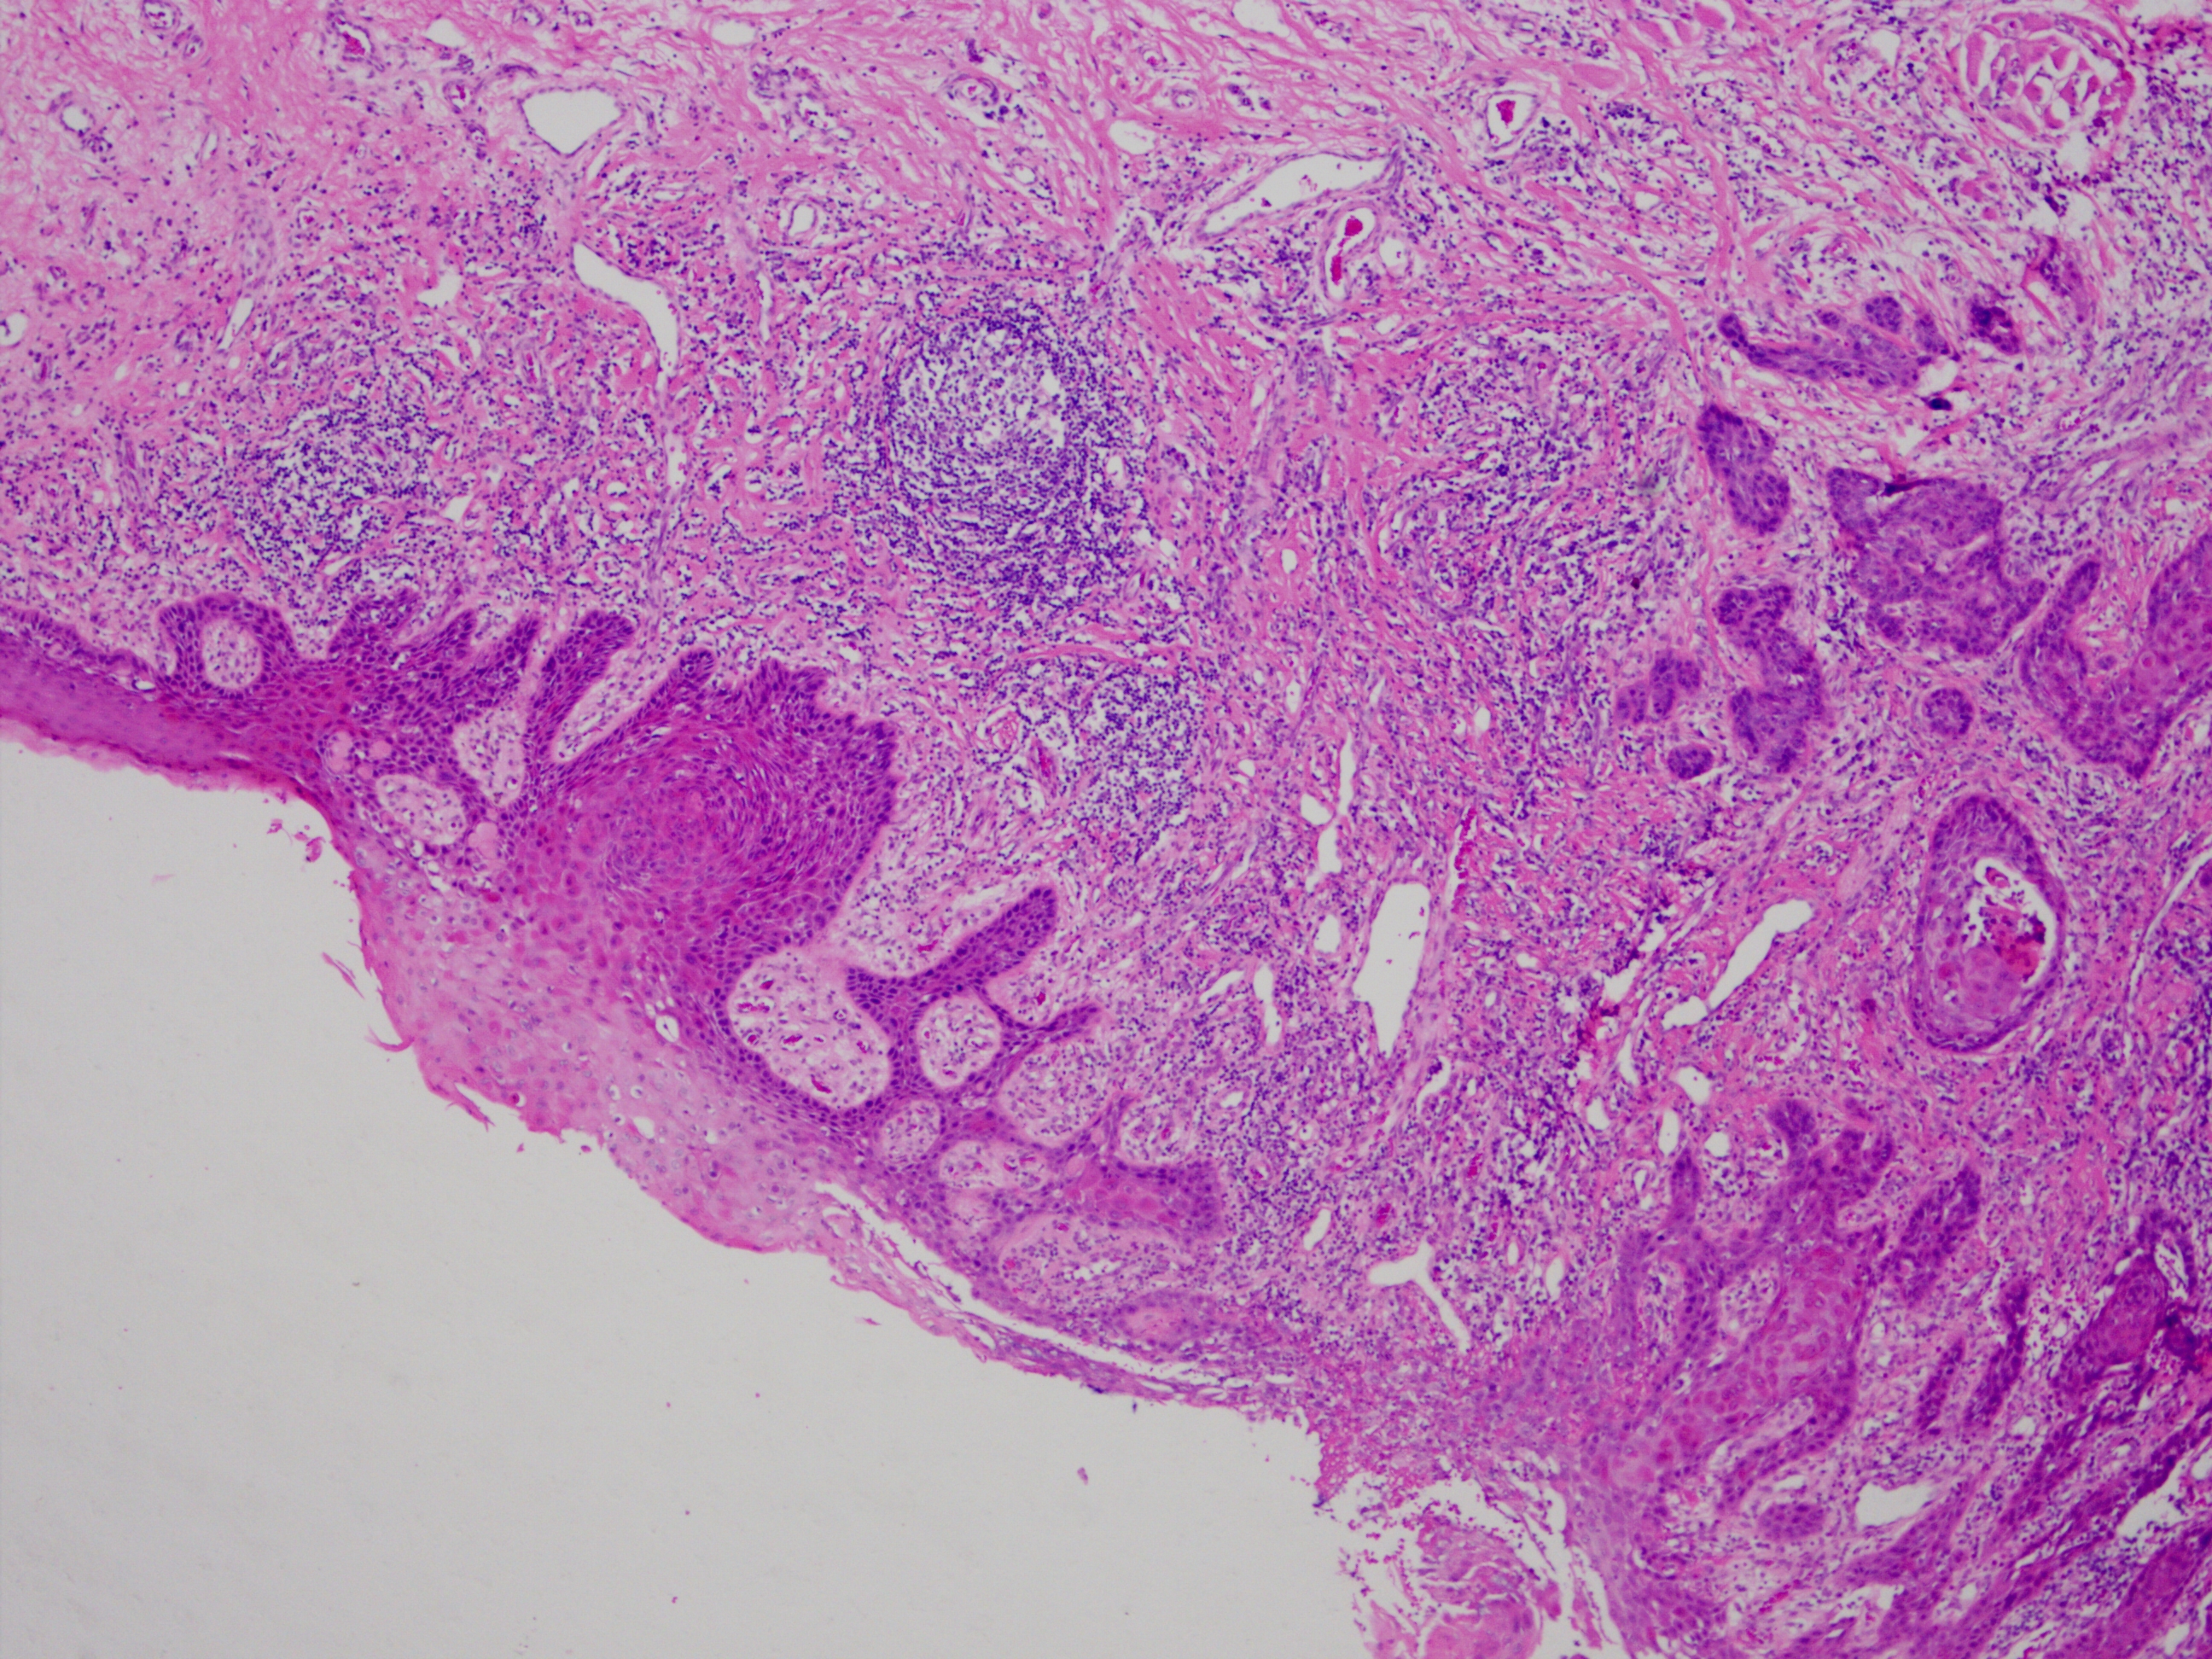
(H&E, 4× objective)
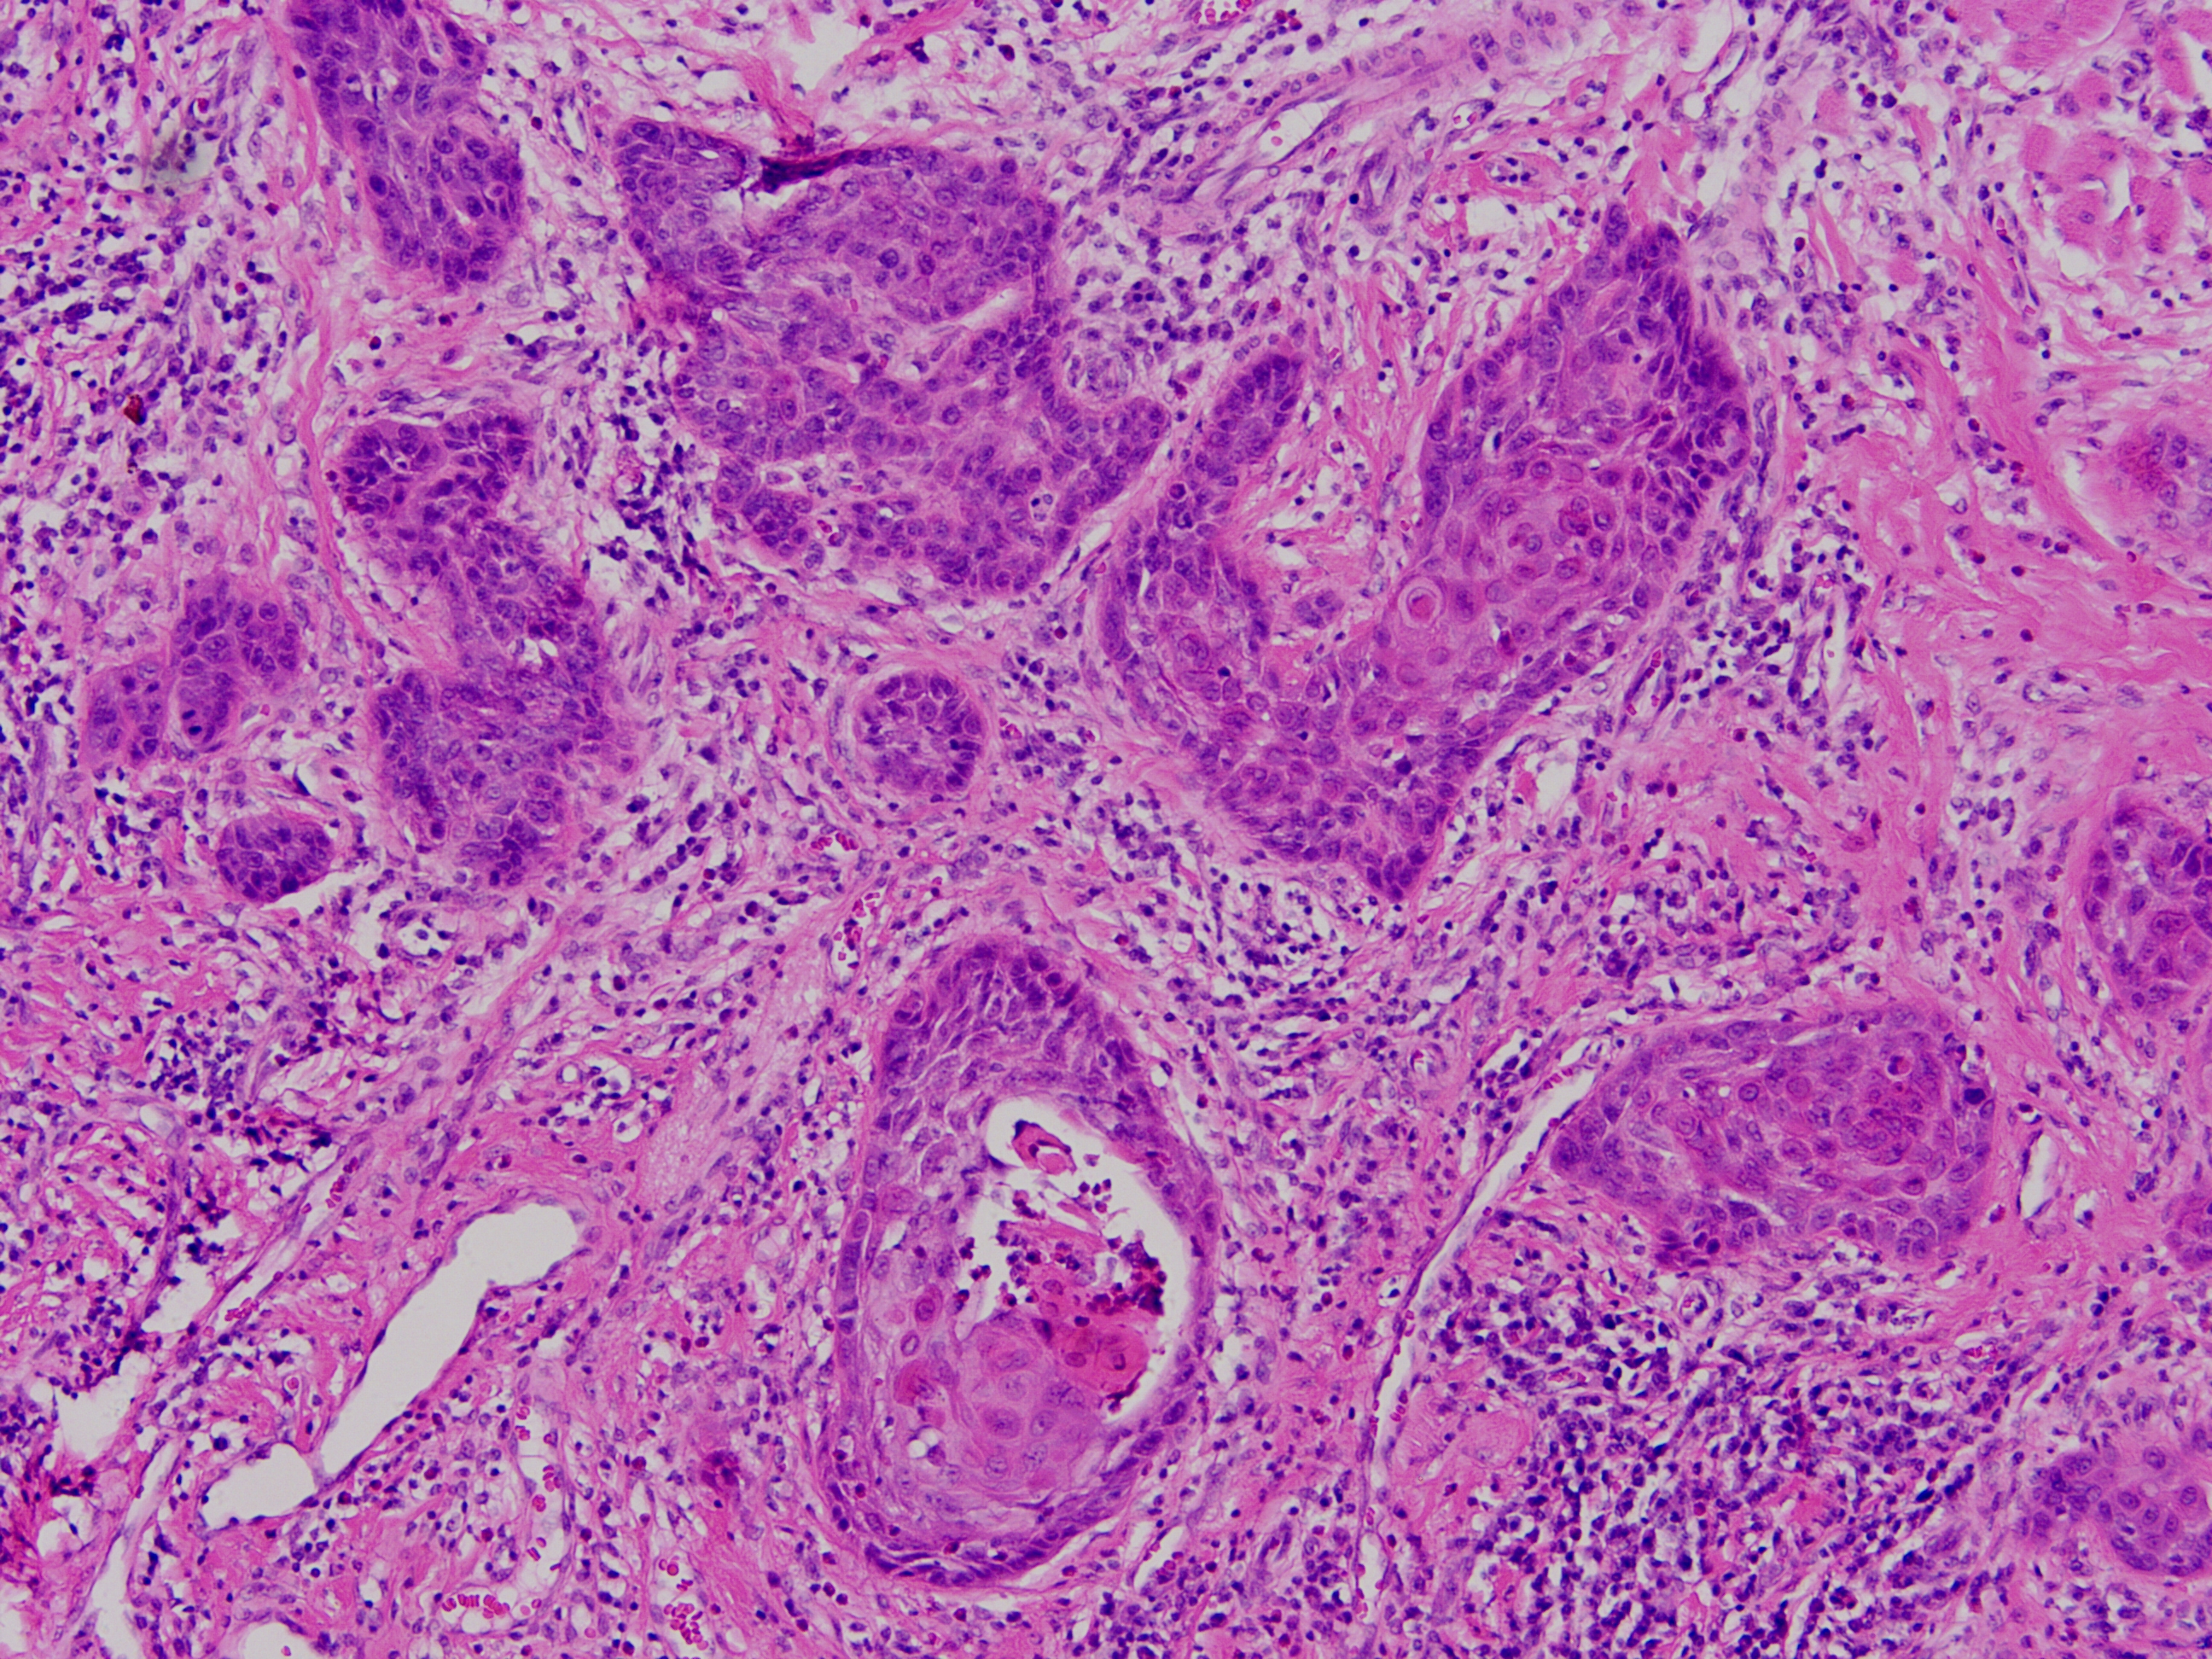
(H&E, 10× objective)
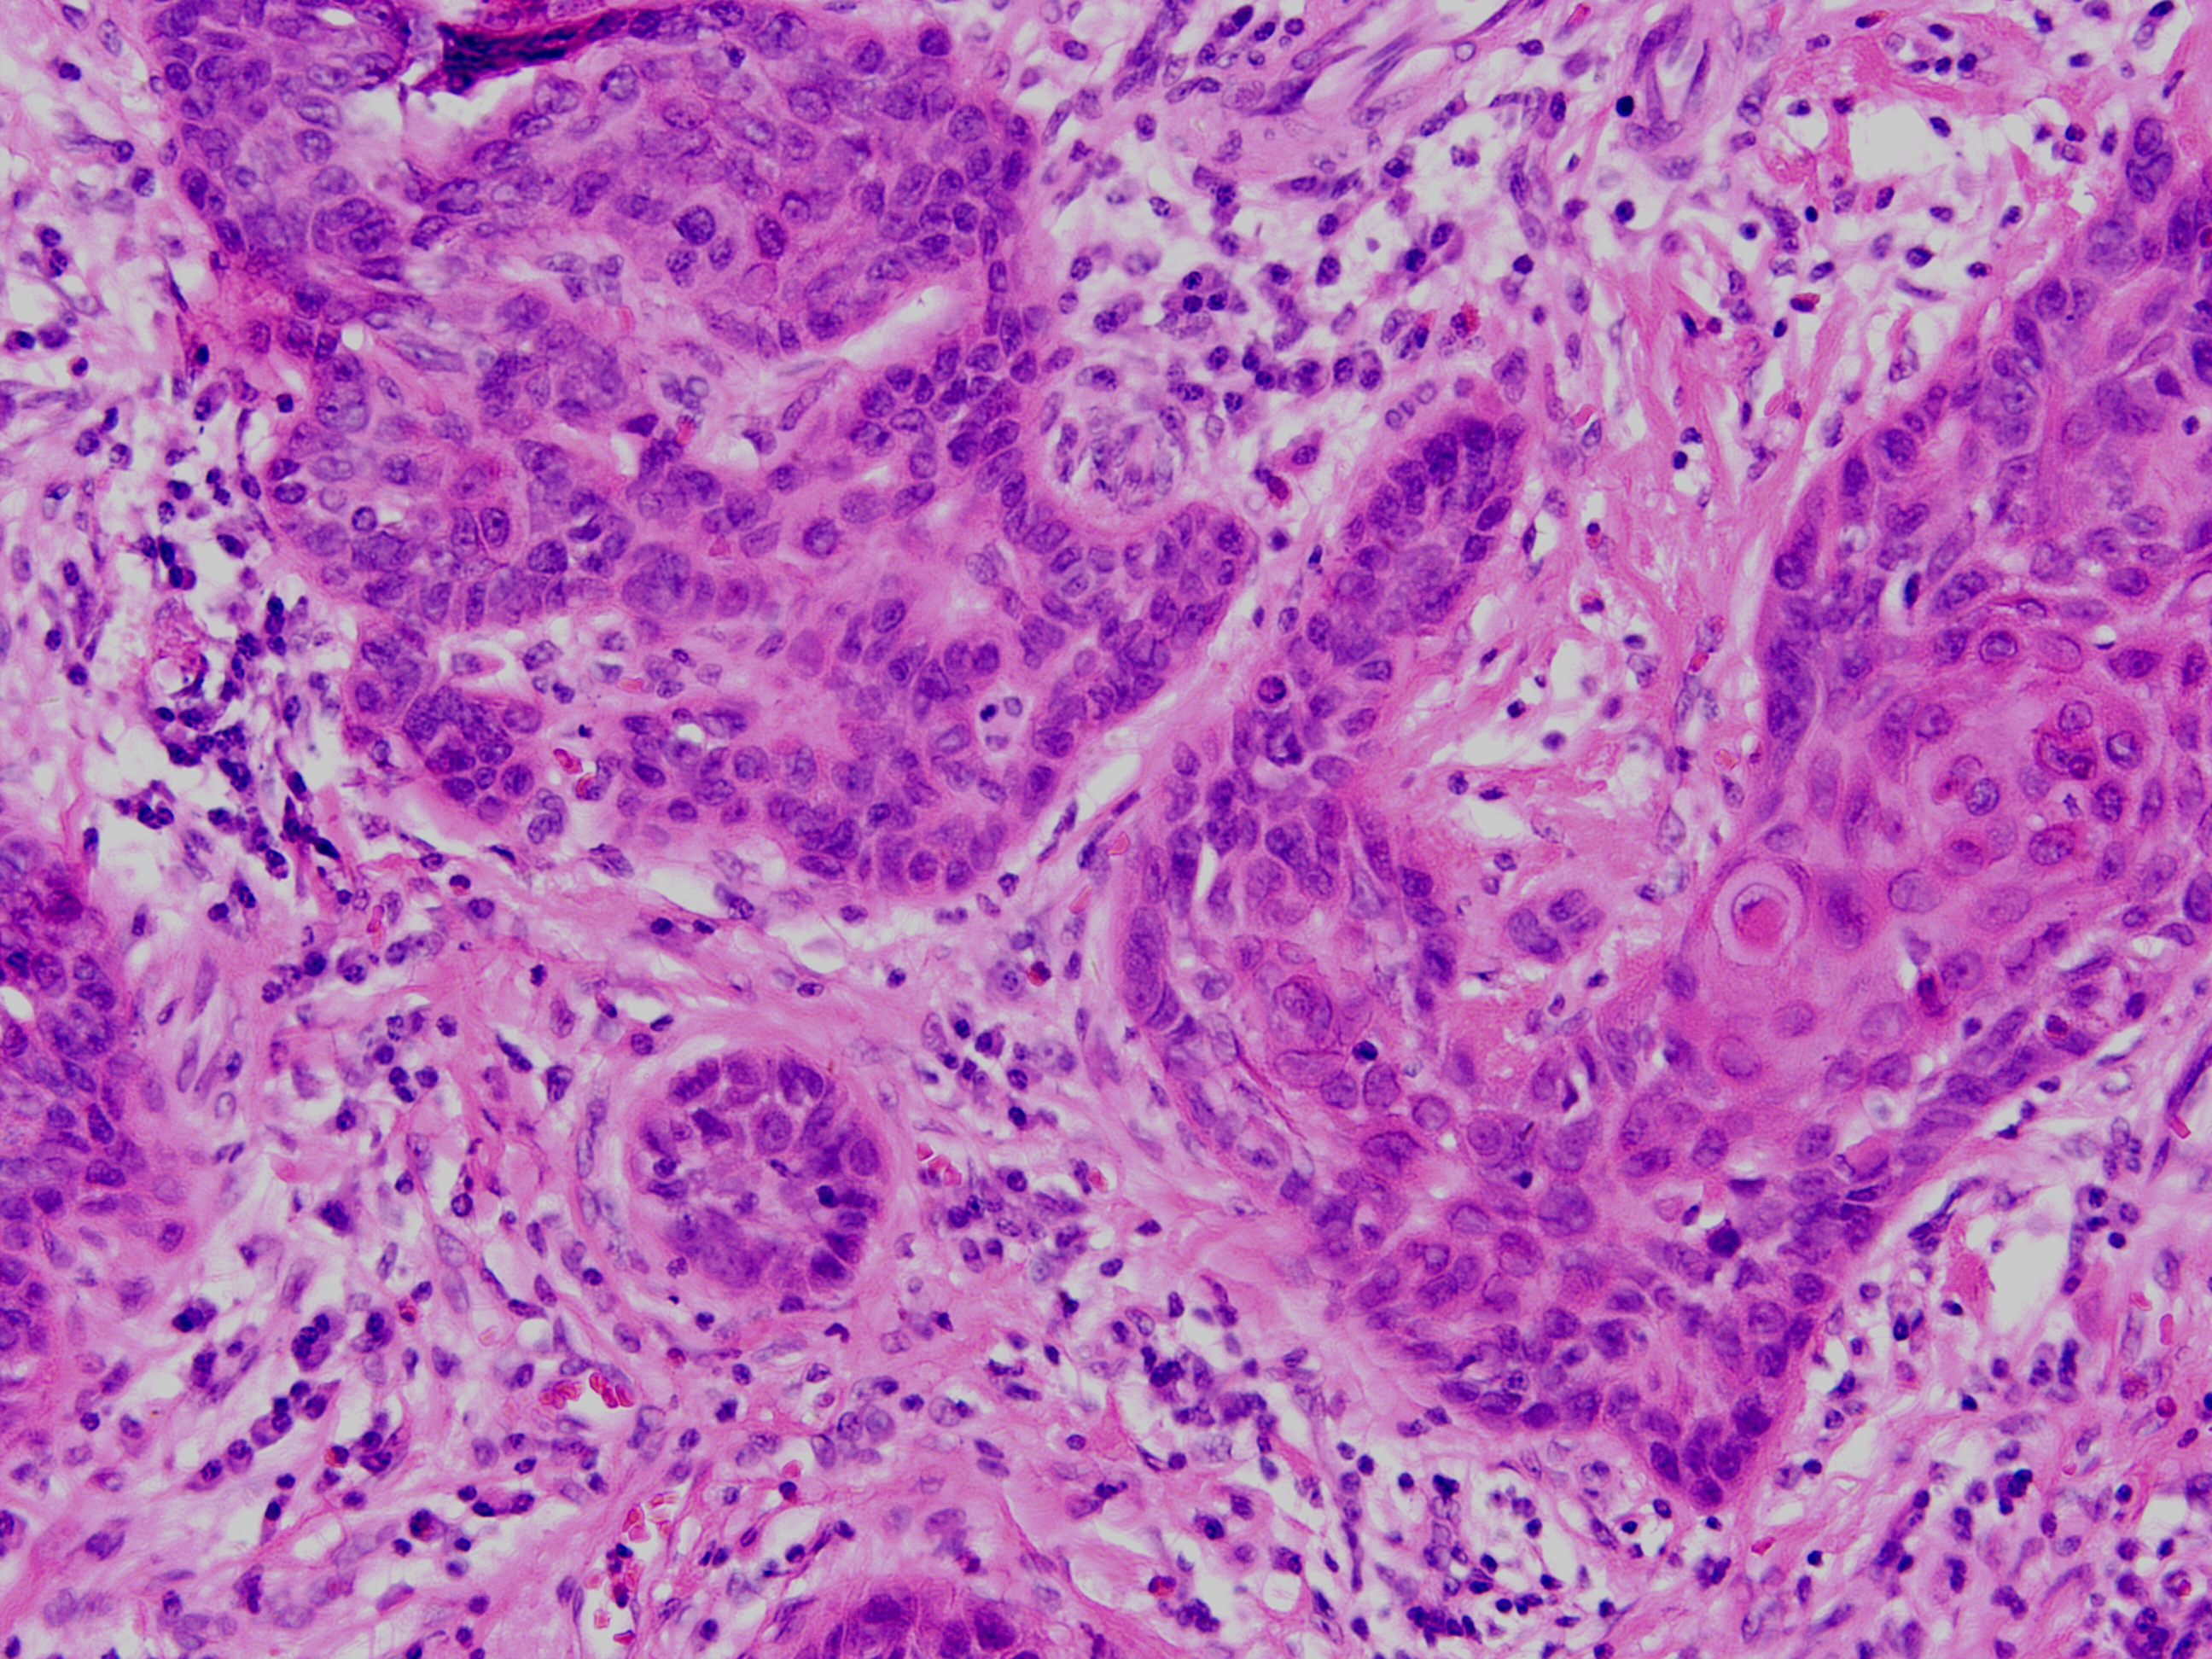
(H&E, 20× objective)
H&E-stained tissue from a patient who had surgery for a lesion of the gingiva or jaw. The photos show the tumor.
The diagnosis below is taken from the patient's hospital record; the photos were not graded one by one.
The patient's tumor was reported as moderately differentiated squamous cell carcinoma (G2).